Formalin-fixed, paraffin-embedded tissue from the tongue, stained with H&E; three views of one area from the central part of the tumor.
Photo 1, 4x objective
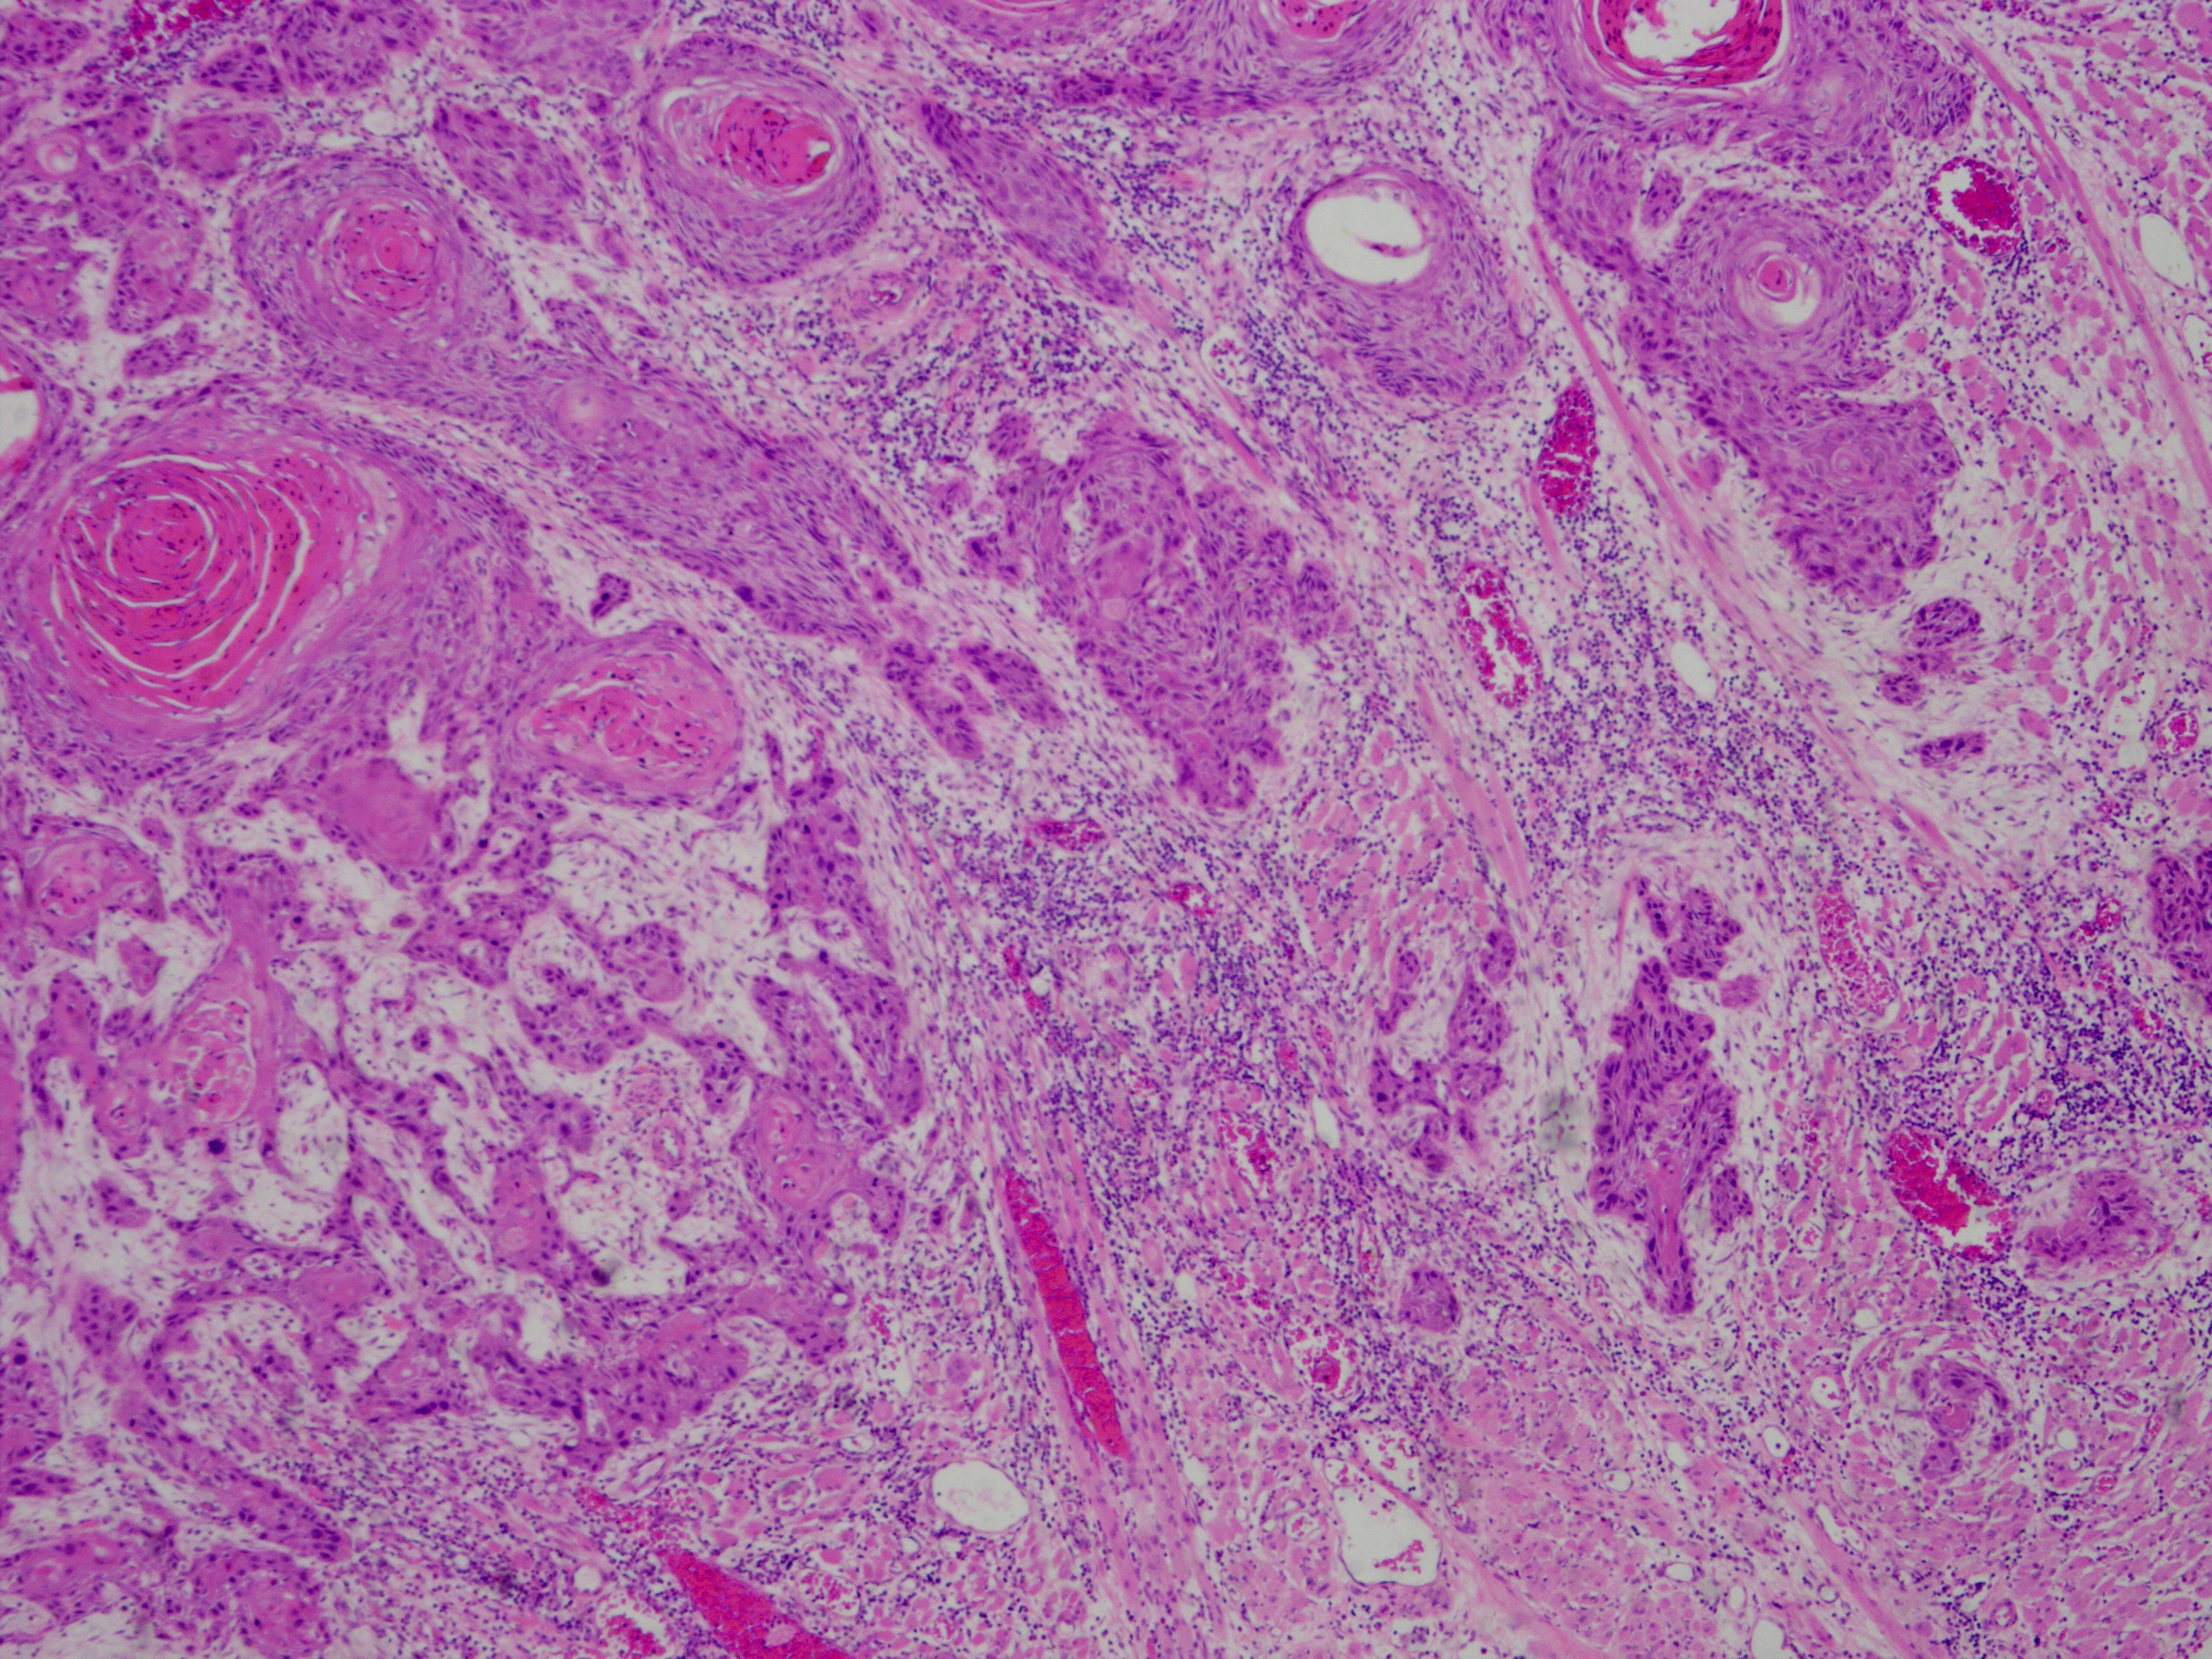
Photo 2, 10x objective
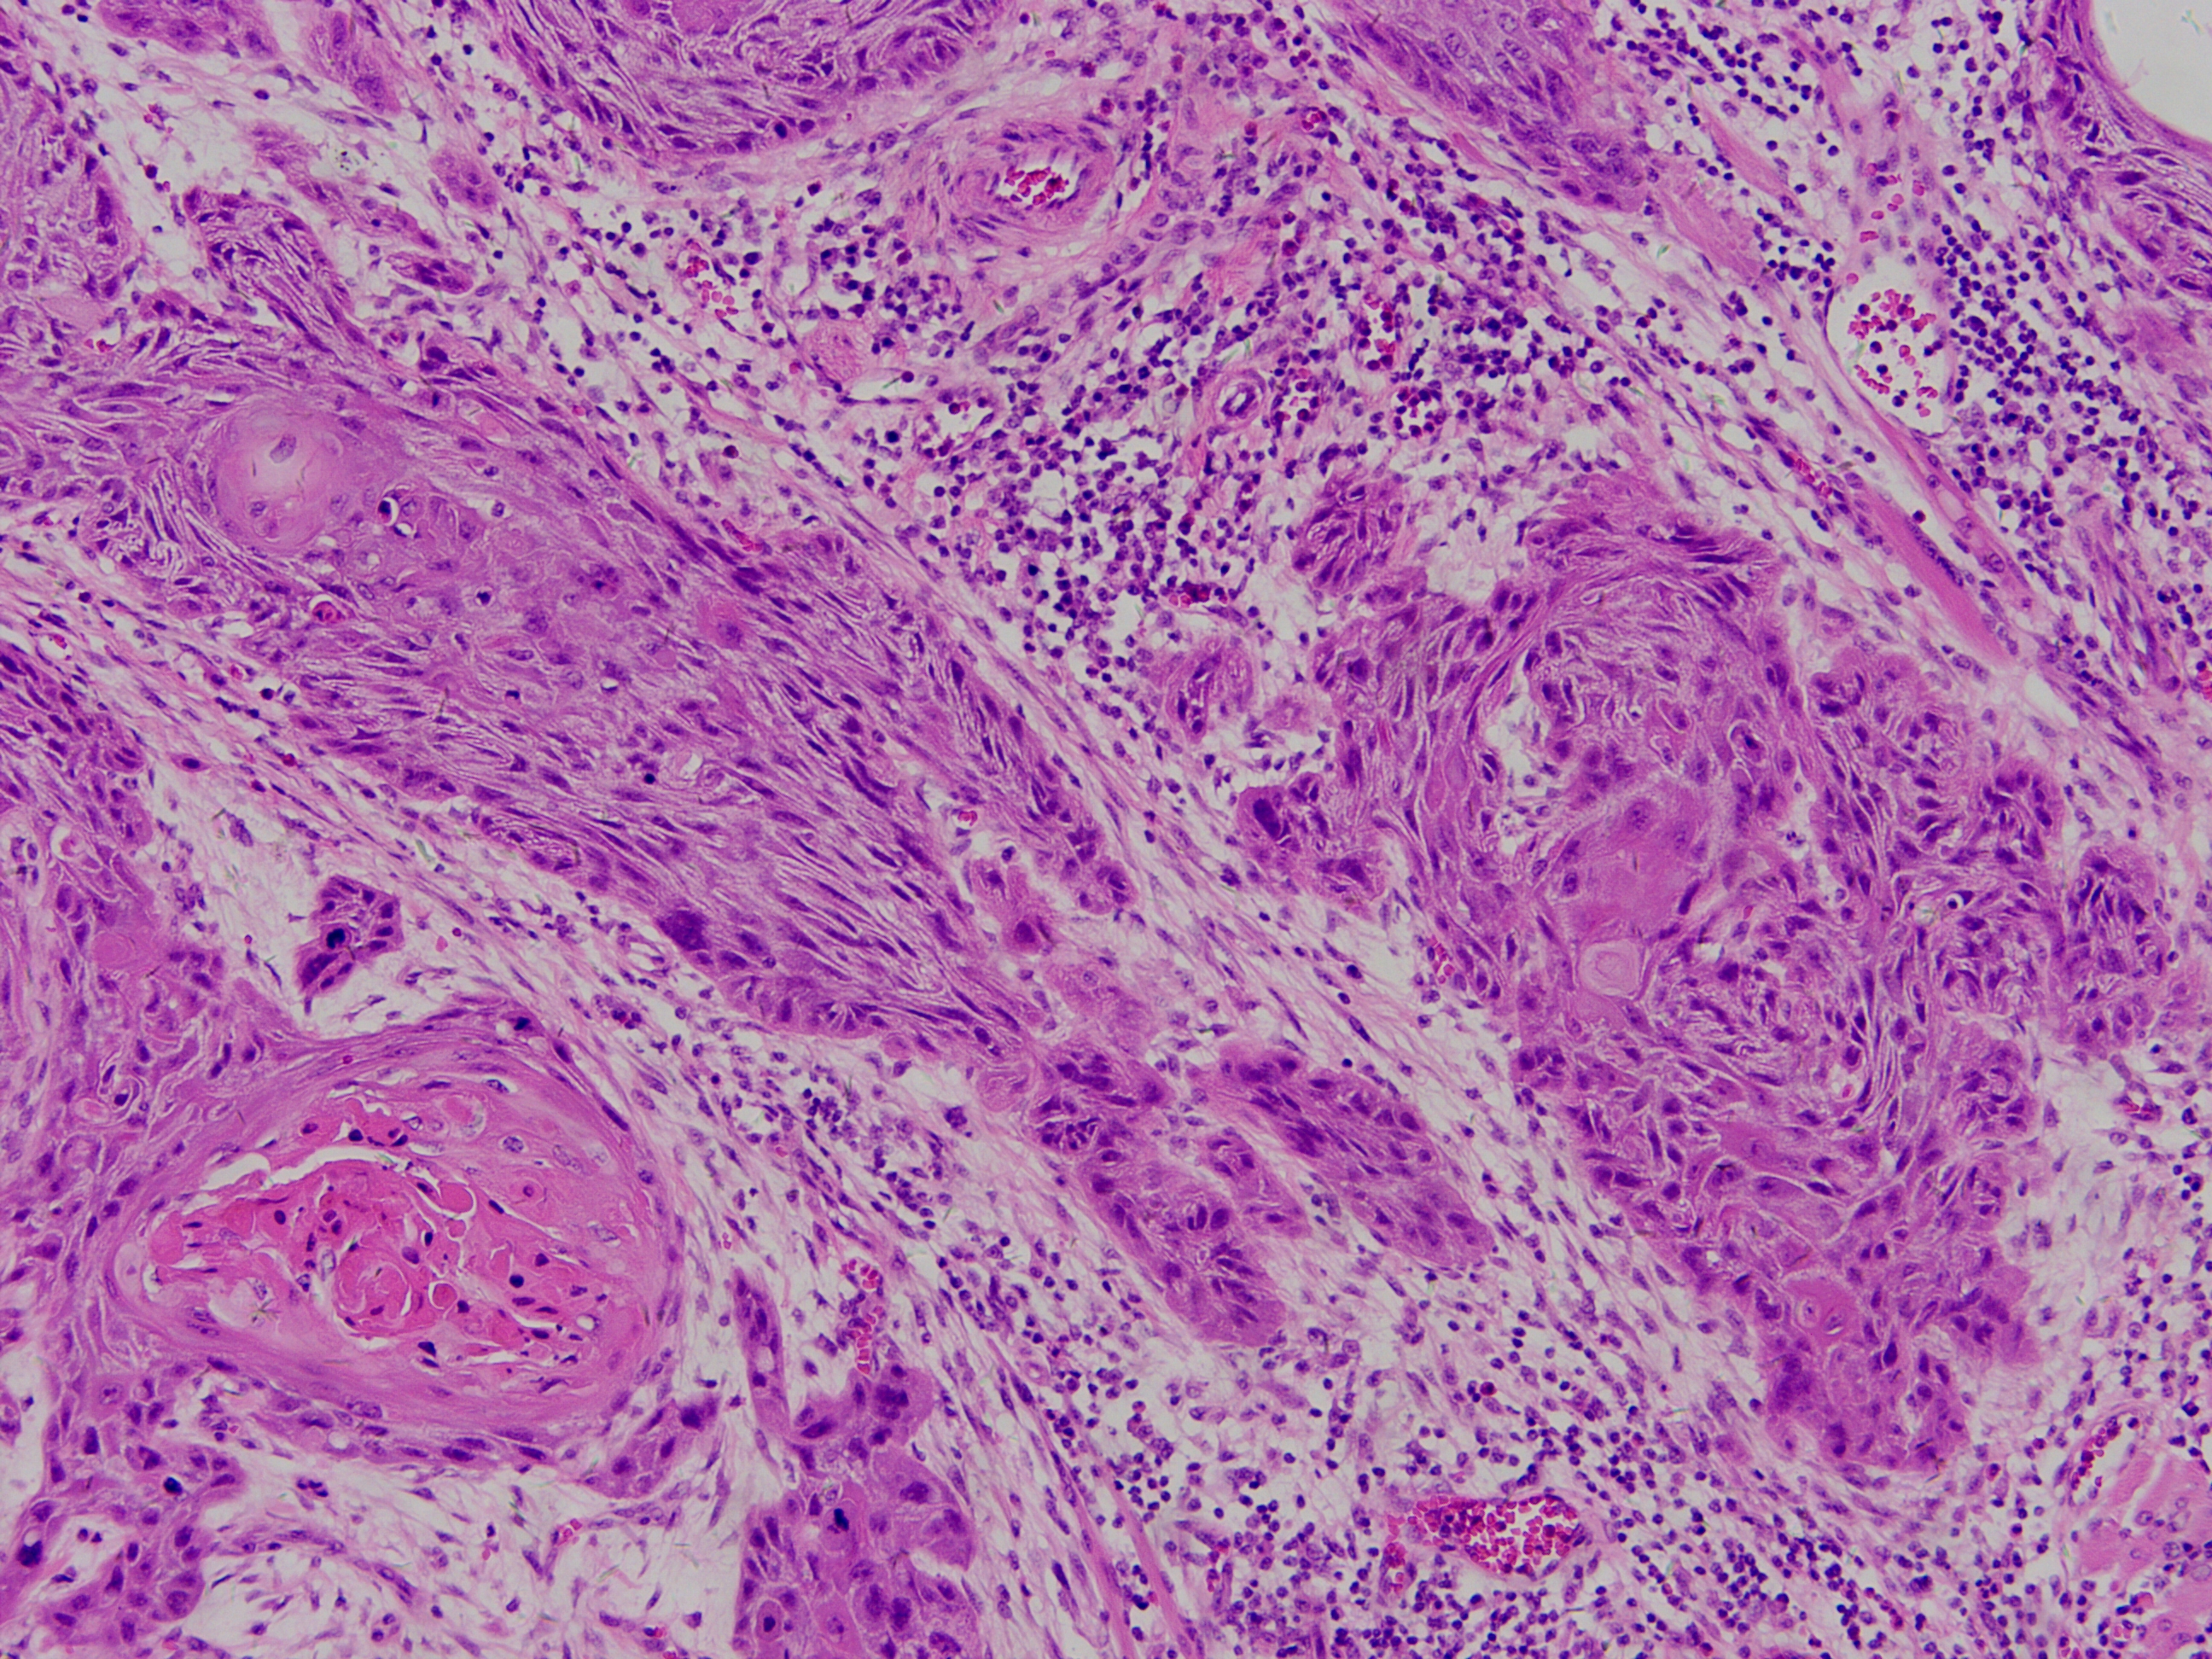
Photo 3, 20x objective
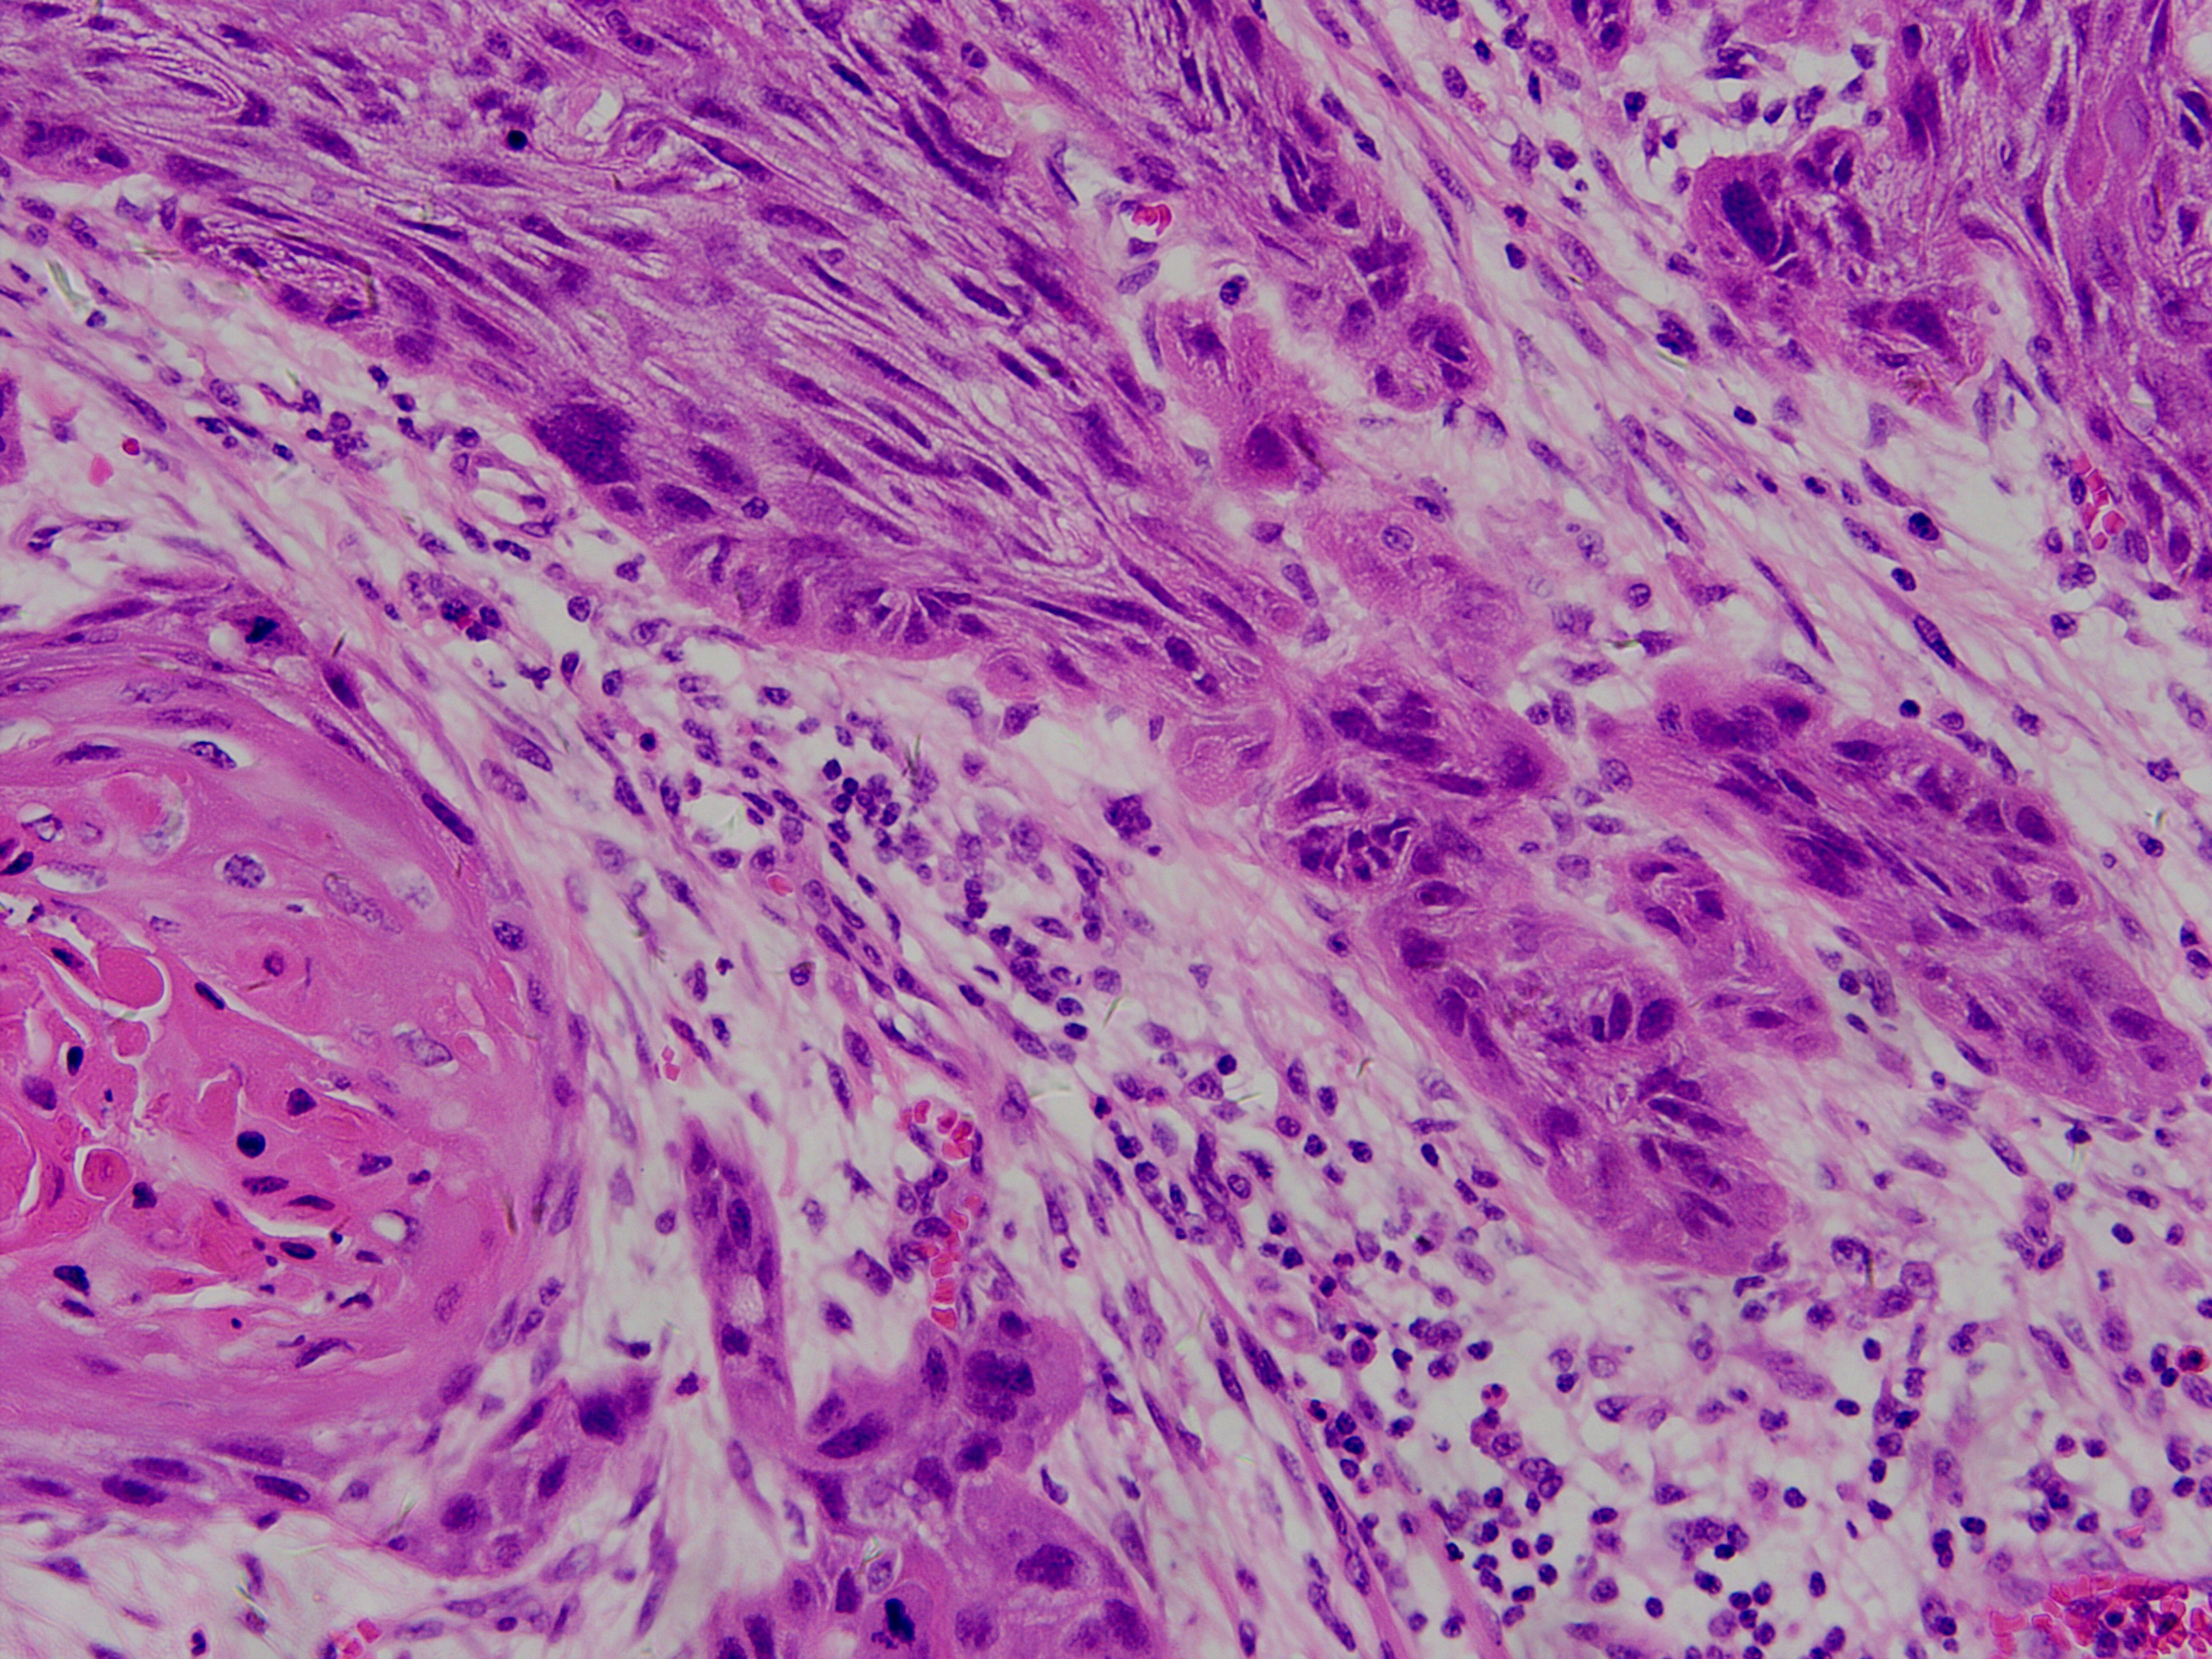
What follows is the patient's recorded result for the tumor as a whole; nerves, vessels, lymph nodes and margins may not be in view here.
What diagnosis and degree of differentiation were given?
Moderately differentiated oral squamous cell carcinoma.
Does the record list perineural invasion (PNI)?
Yes.
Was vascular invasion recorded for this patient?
No.
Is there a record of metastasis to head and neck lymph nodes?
No.
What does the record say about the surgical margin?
Clear of tumor.